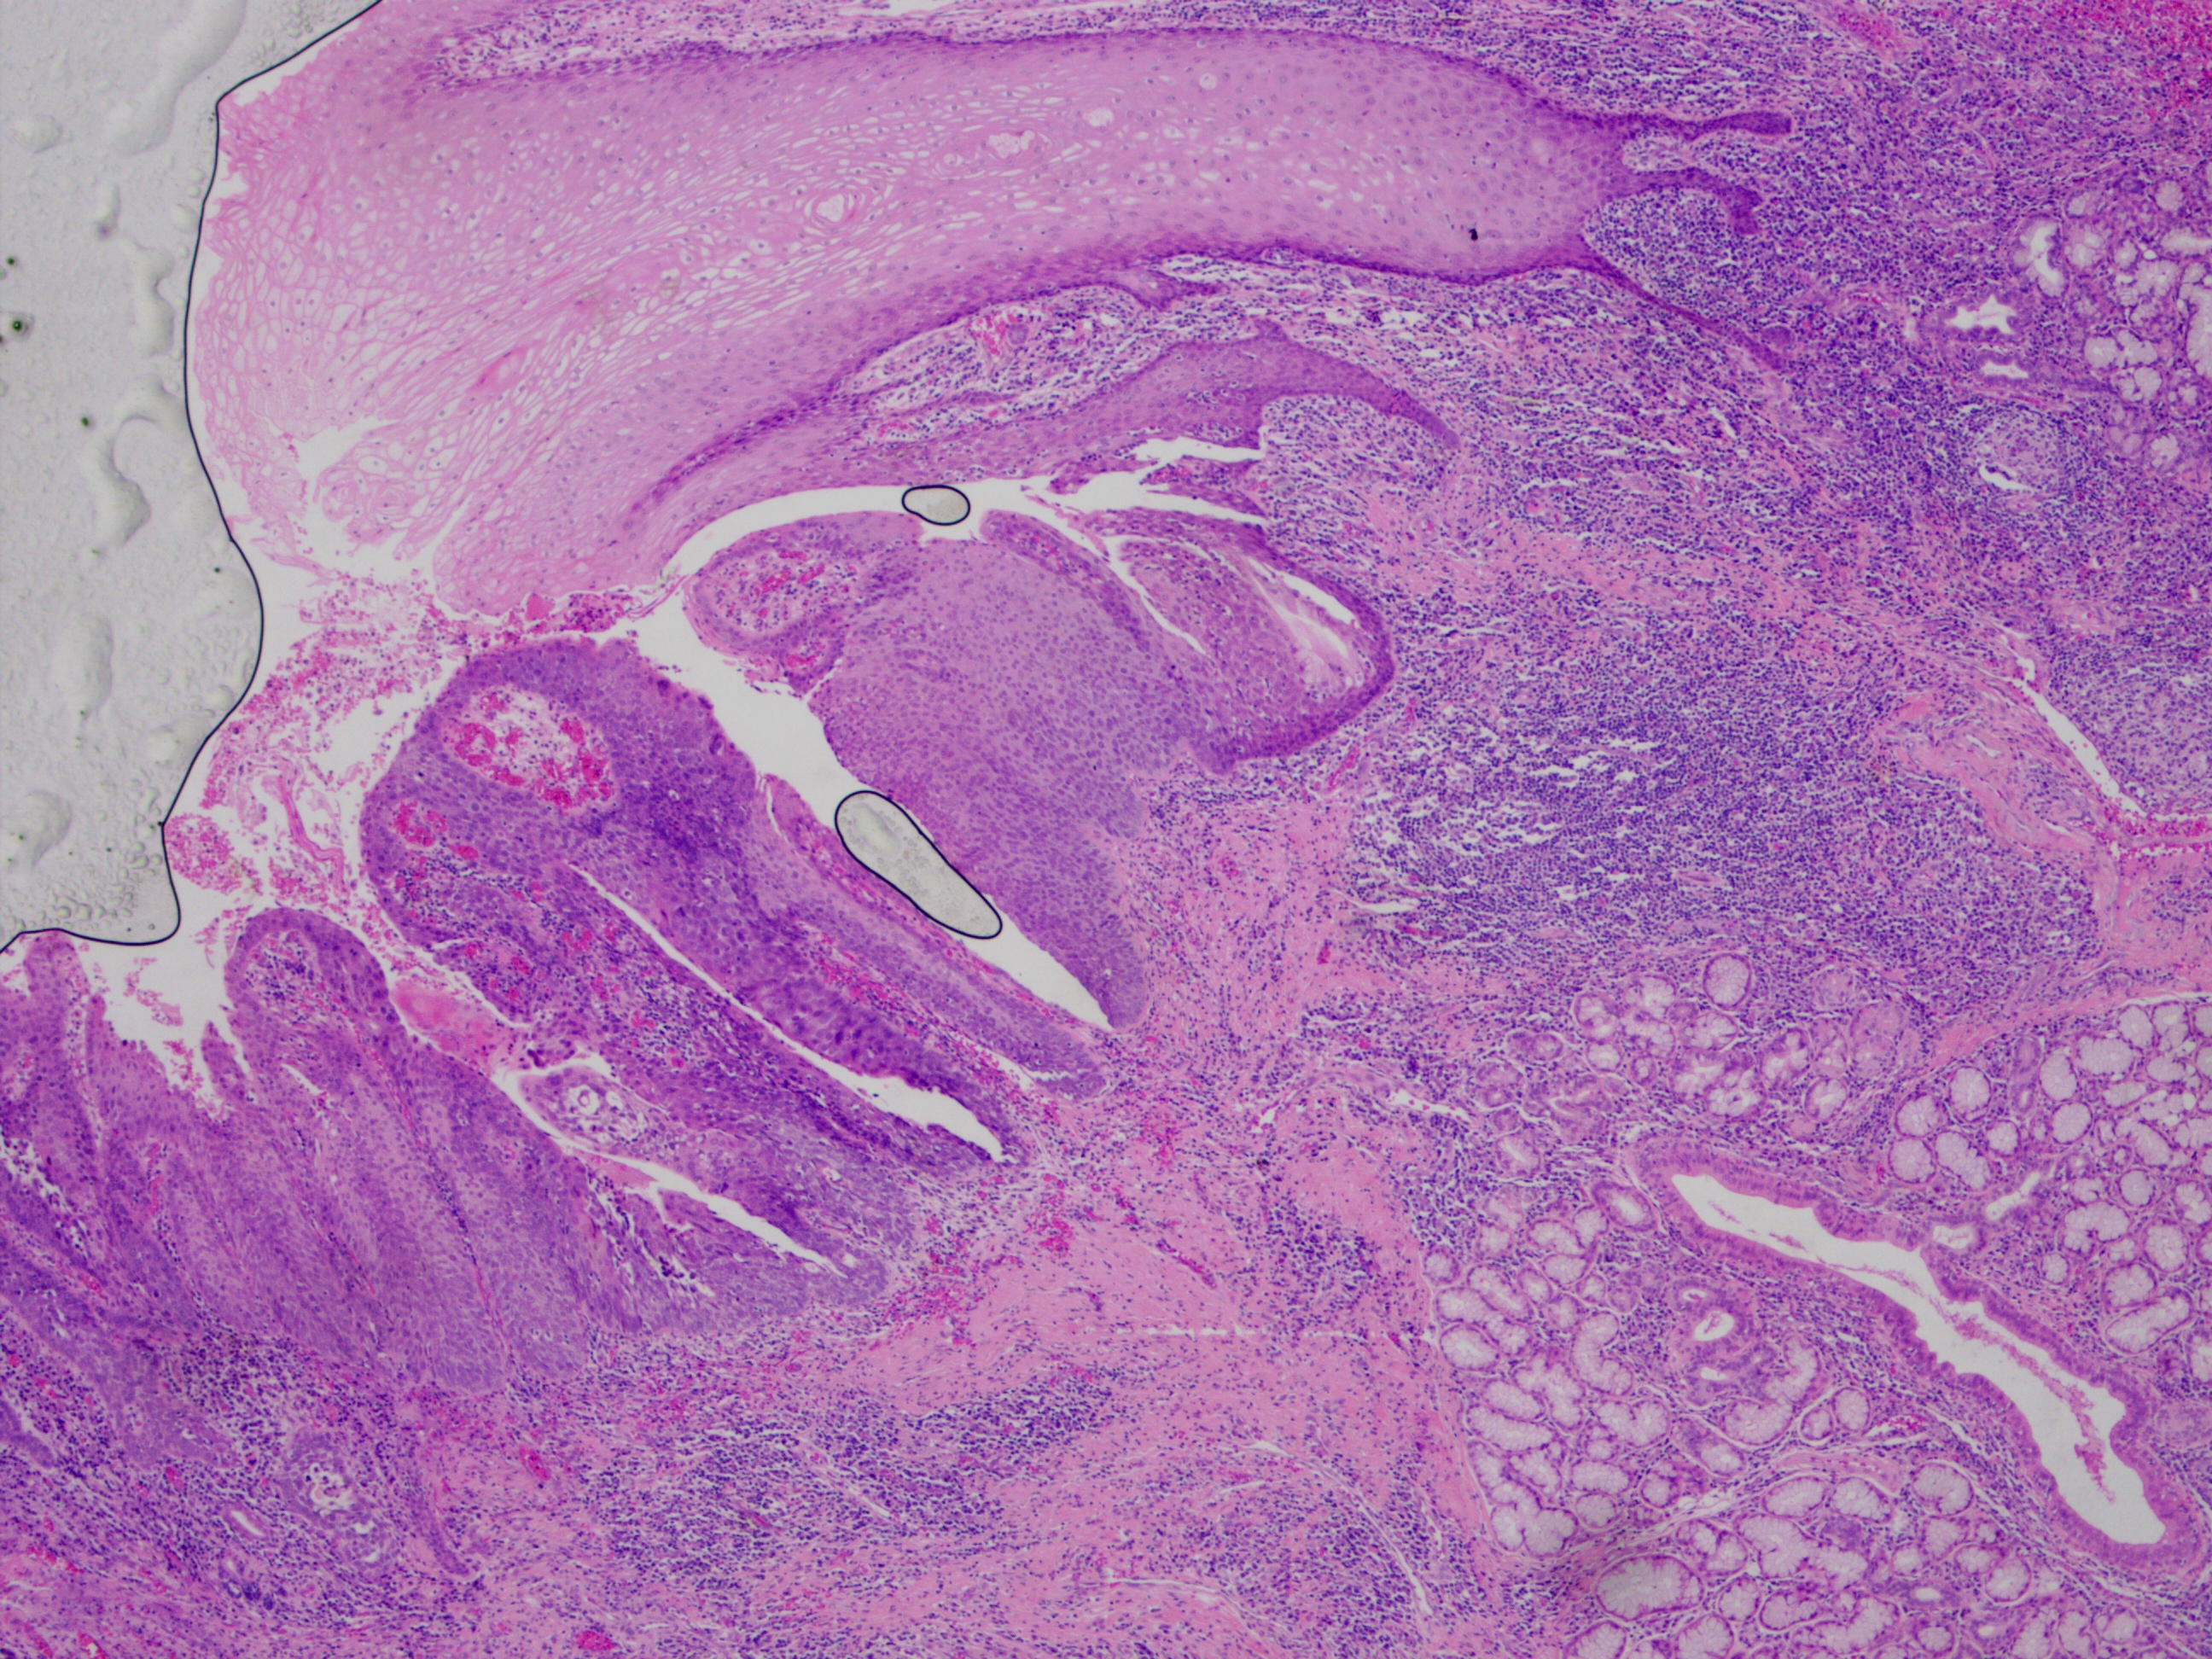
Figure 1. H&E, ×40.
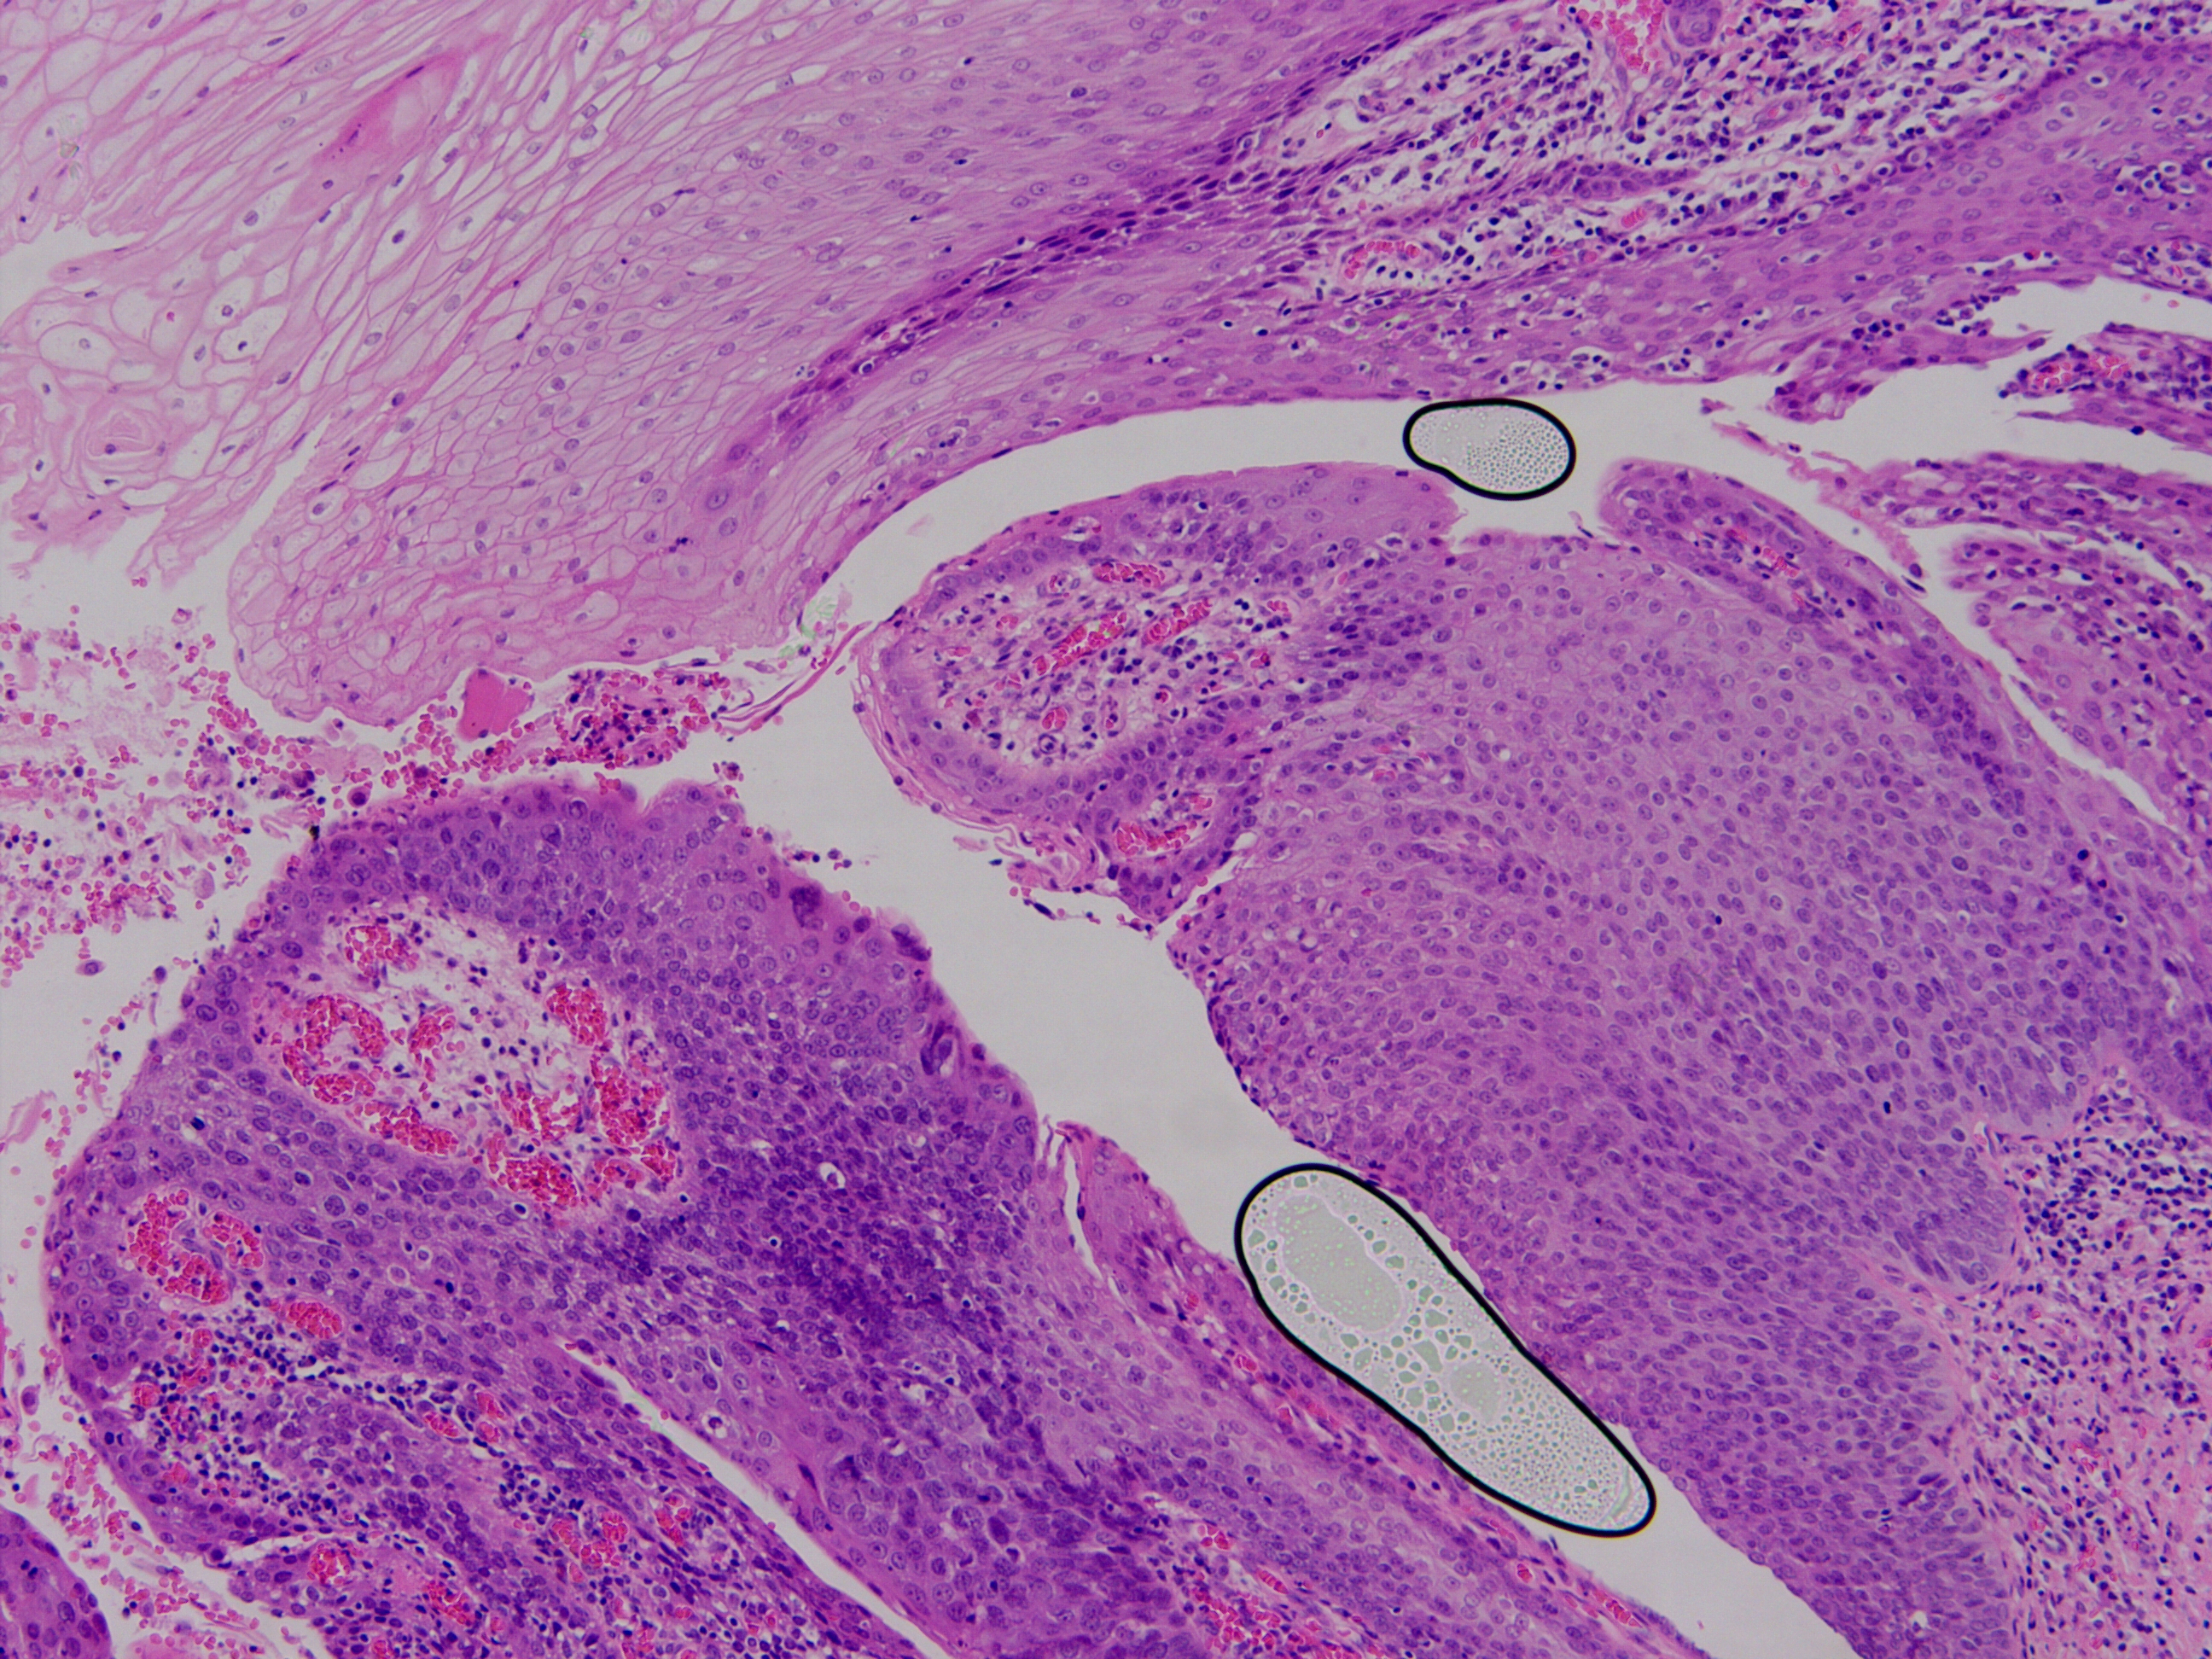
Figure 2. H&E, ×100.
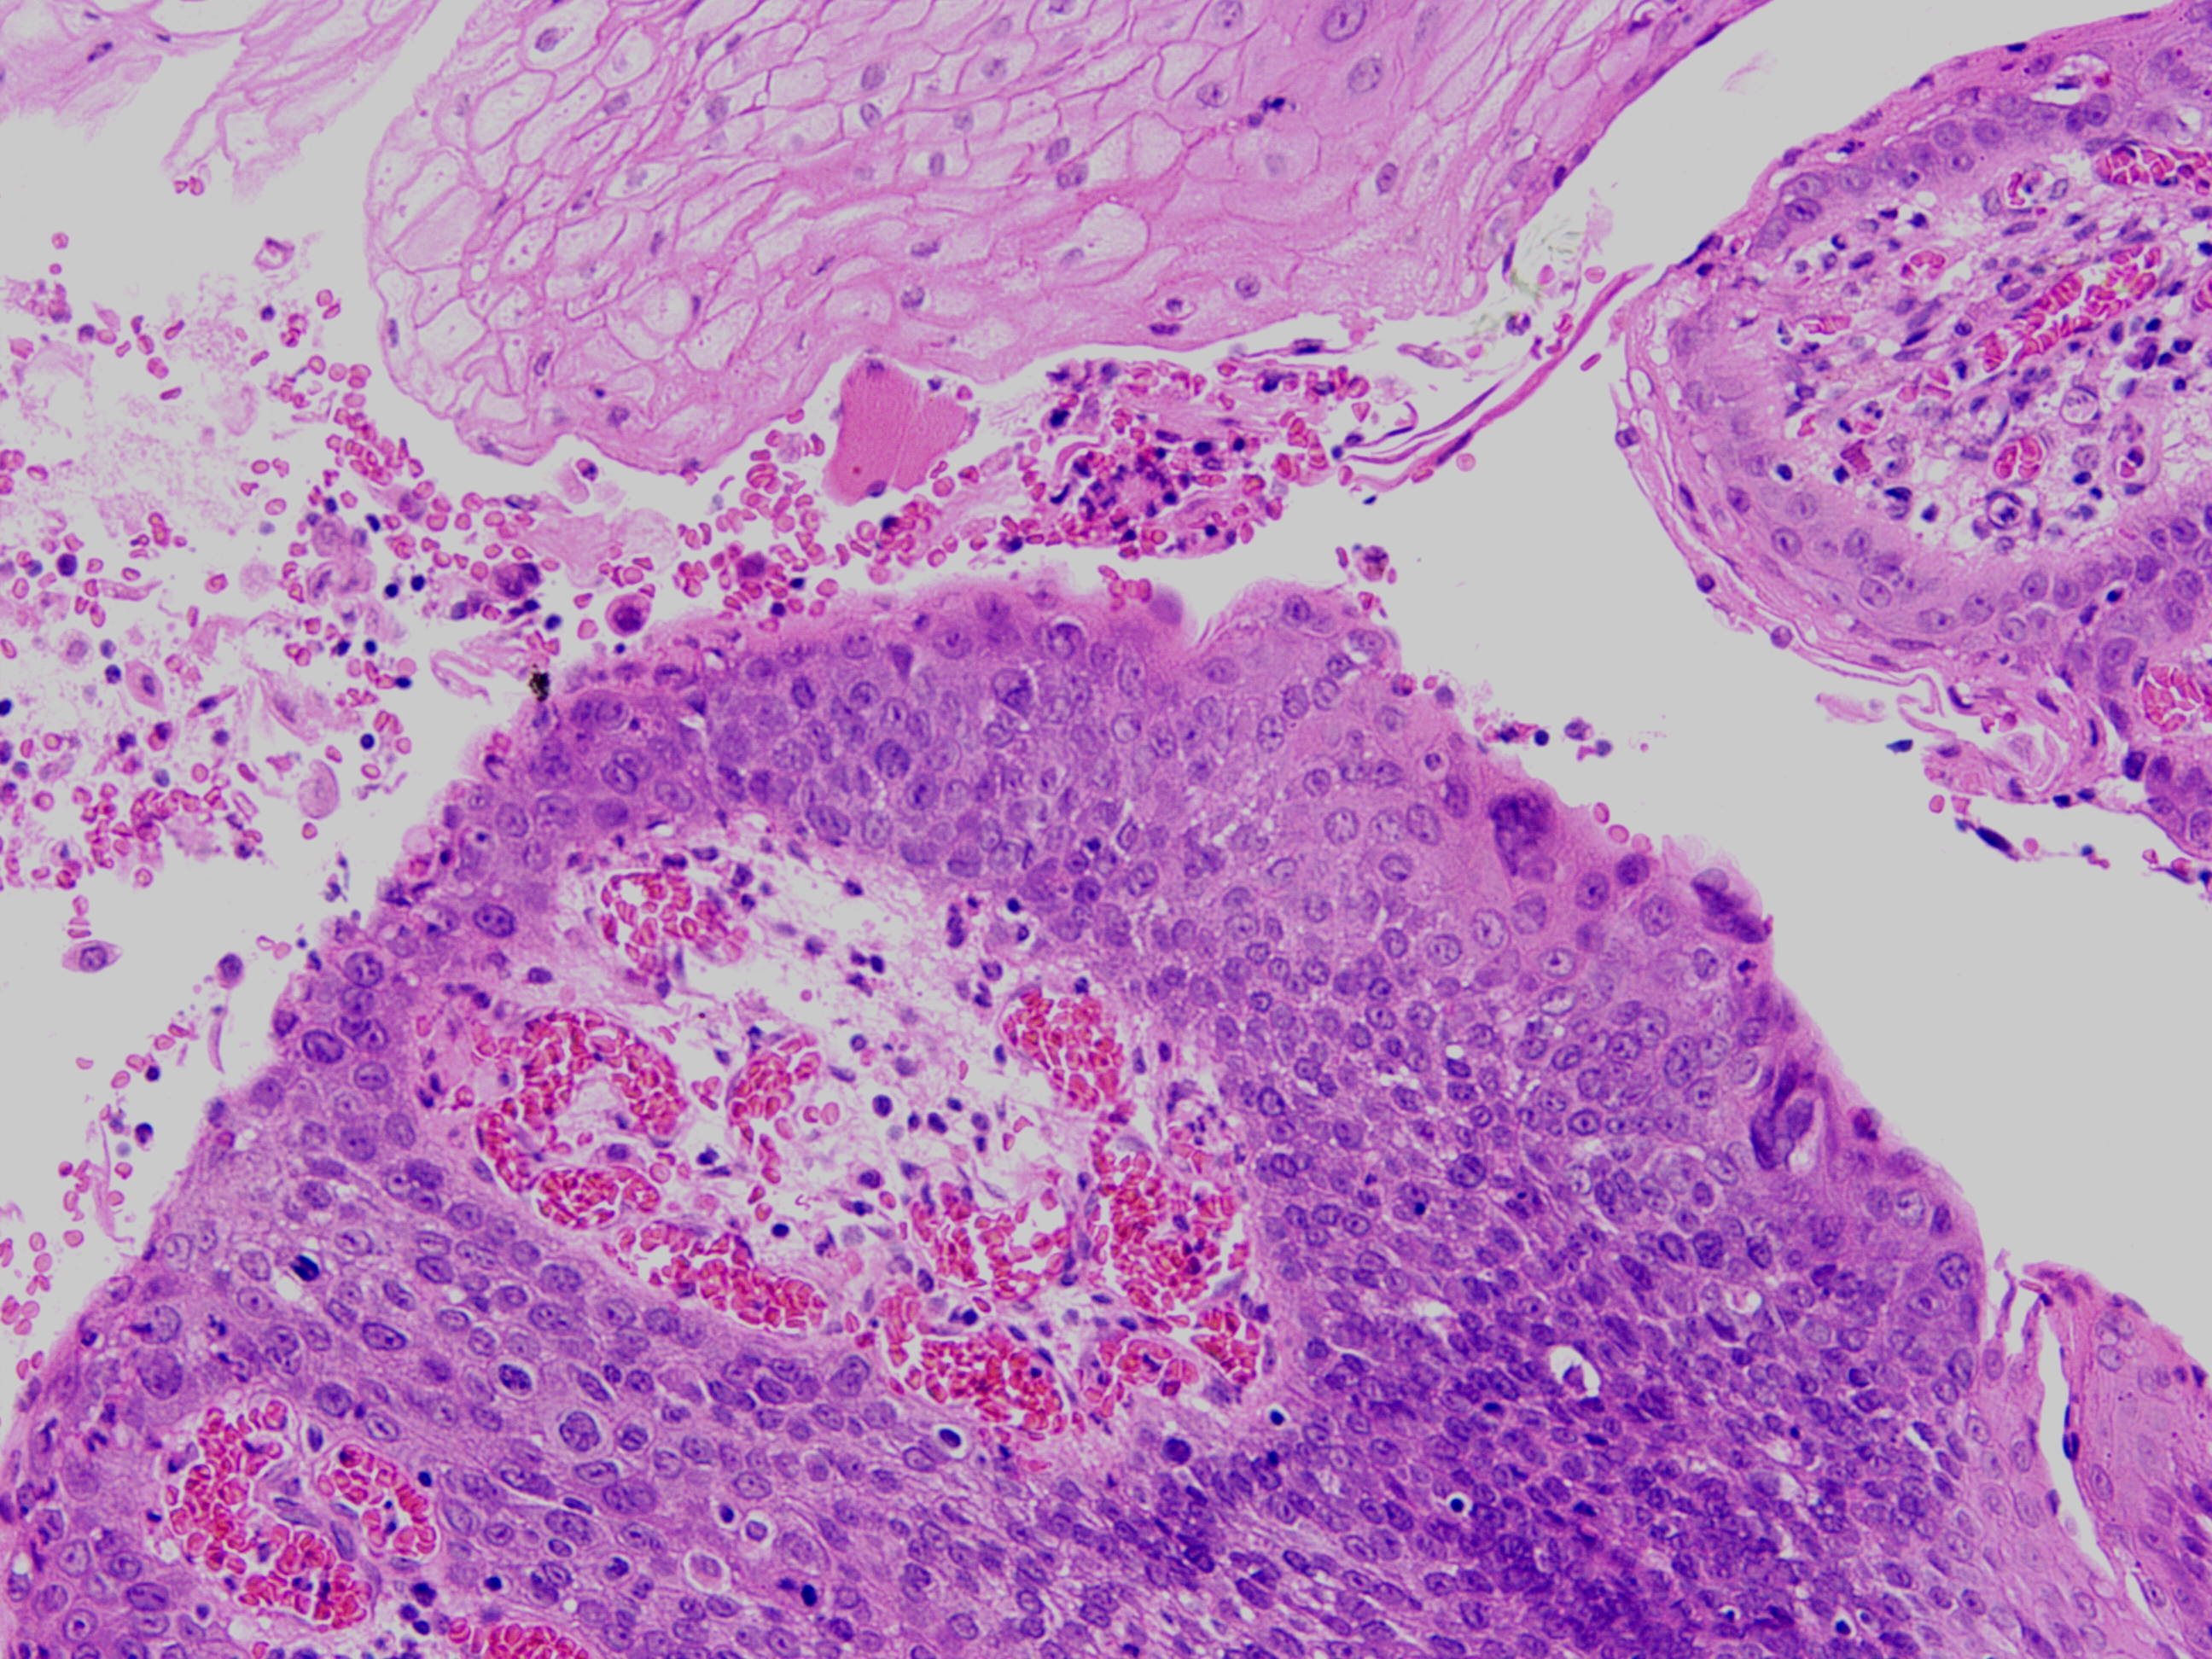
Figure 3. H&E, ×200.
H&E section from the oropharynx or palate showing the tumor.
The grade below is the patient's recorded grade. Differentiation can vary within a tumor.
The diagnosis is squamous cell carcinoma, moderately differentiated.